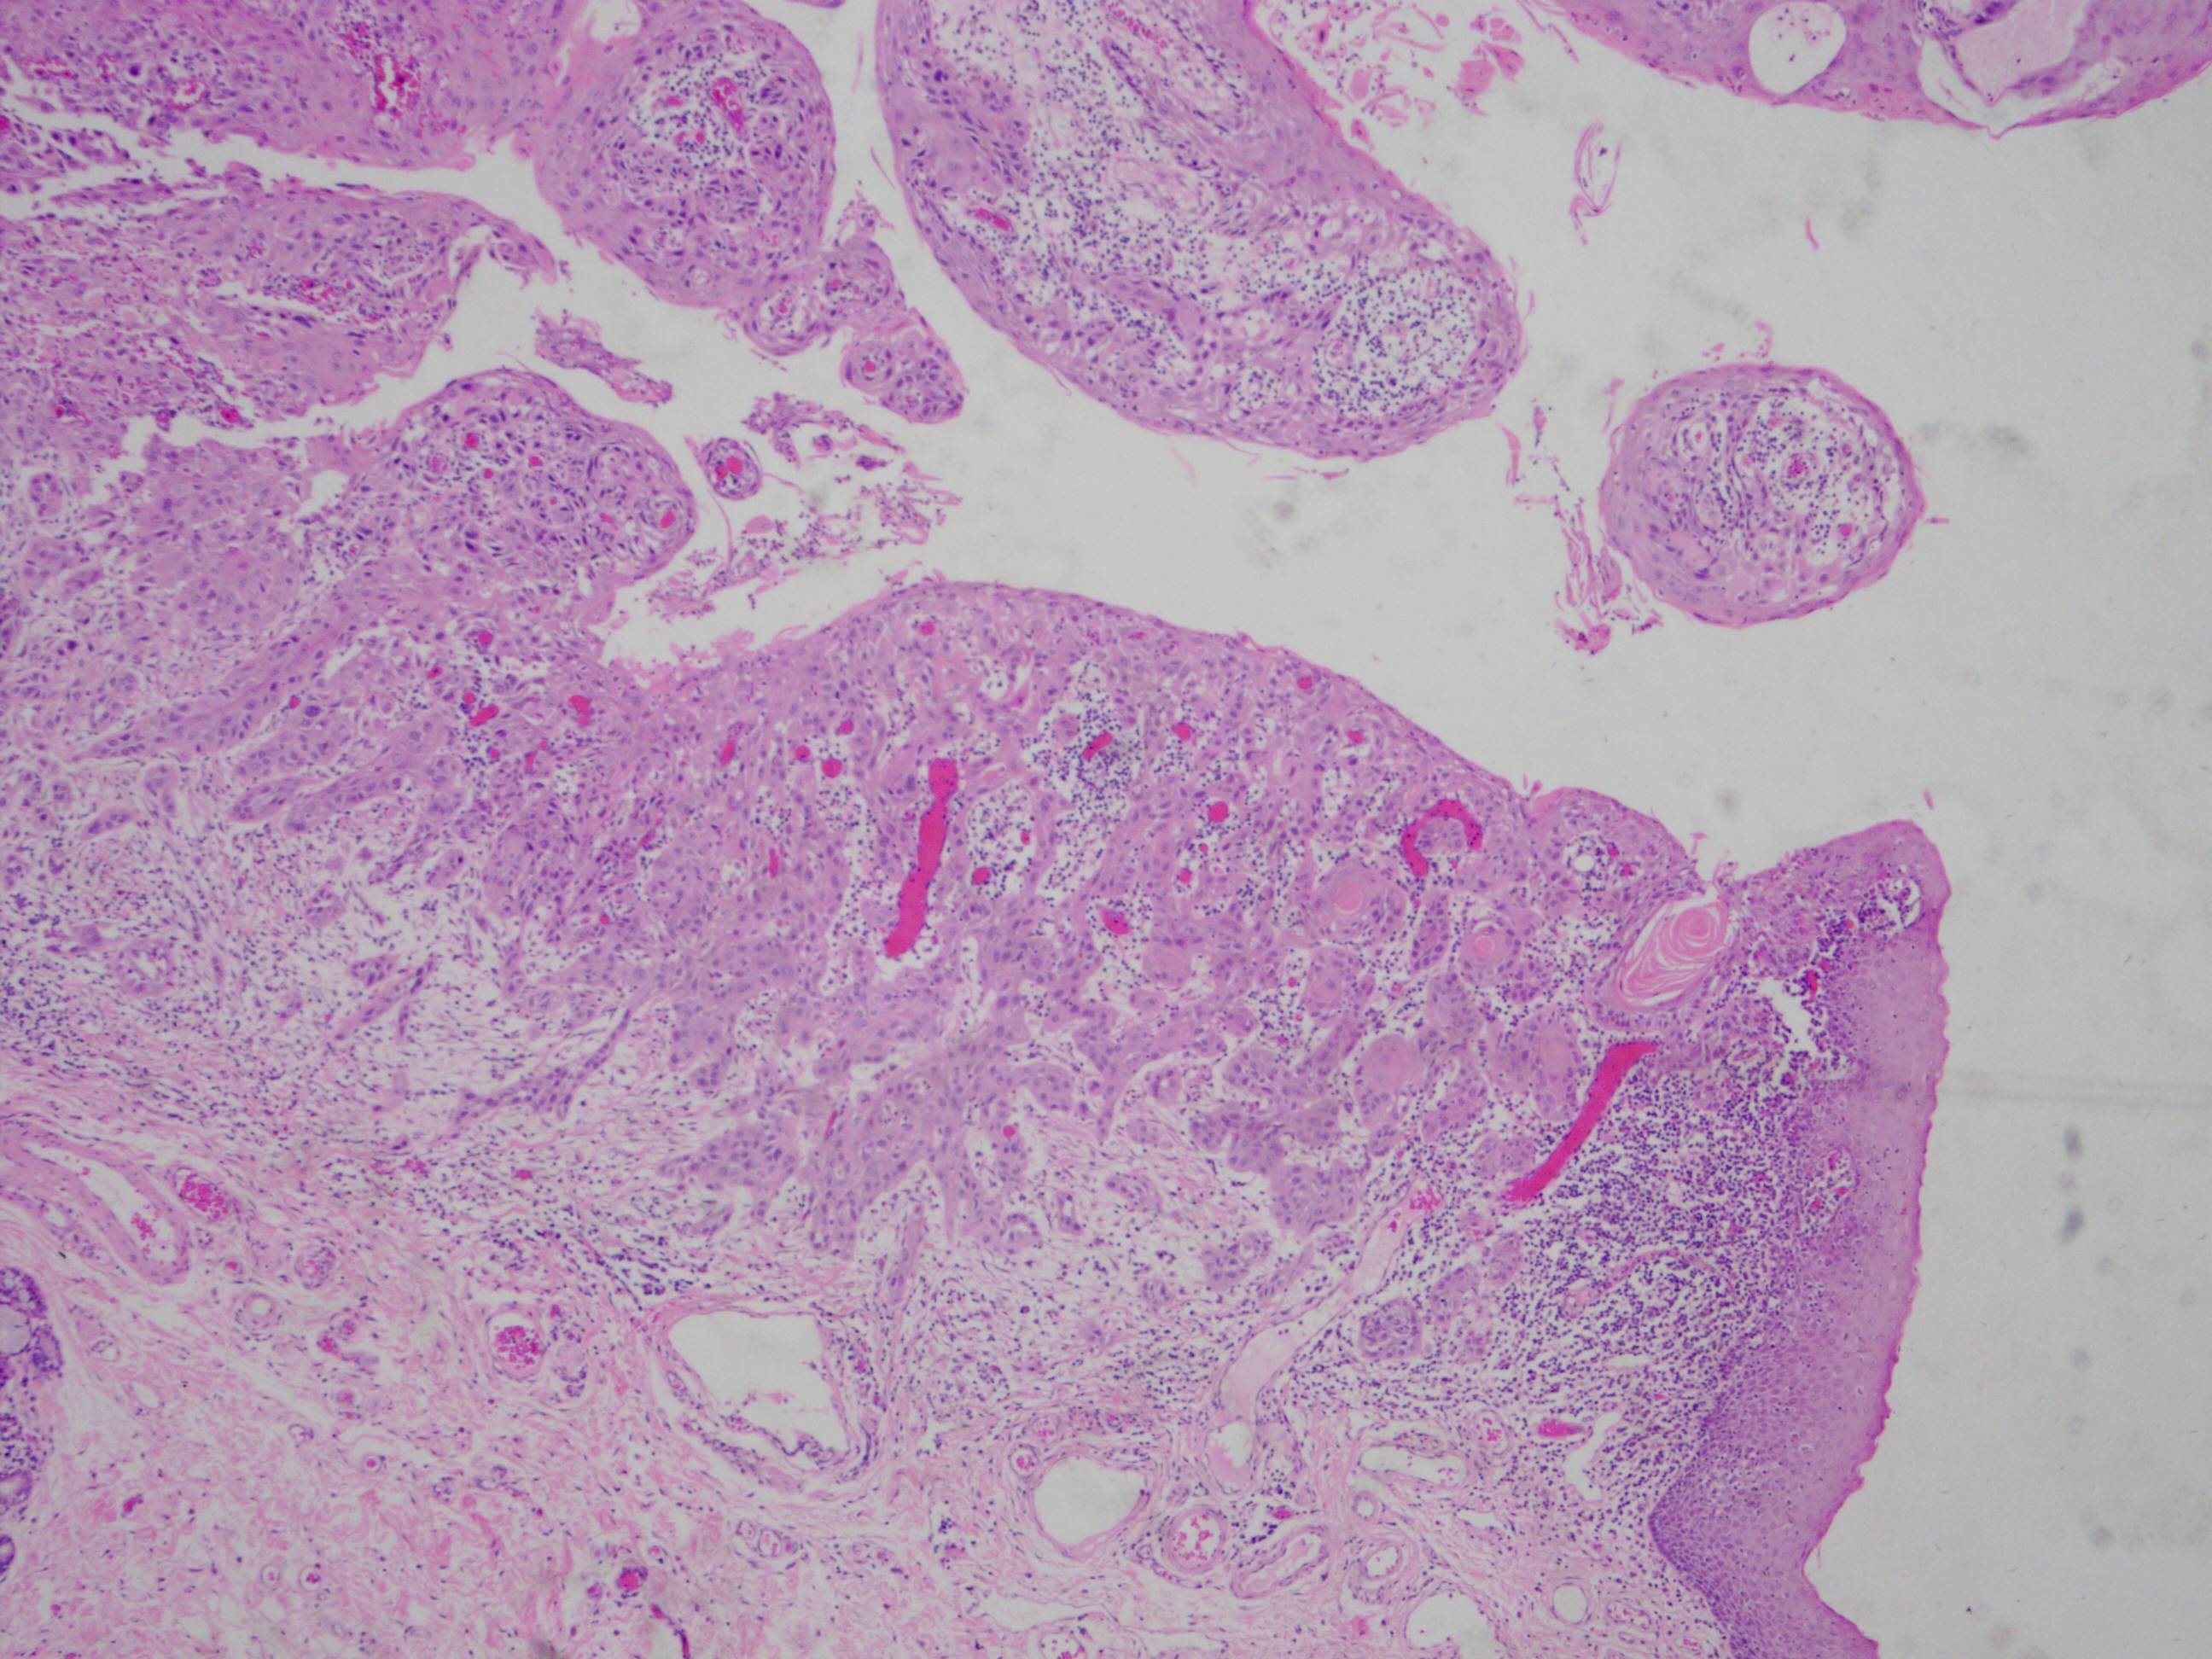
(H&E, total magnification 40×)
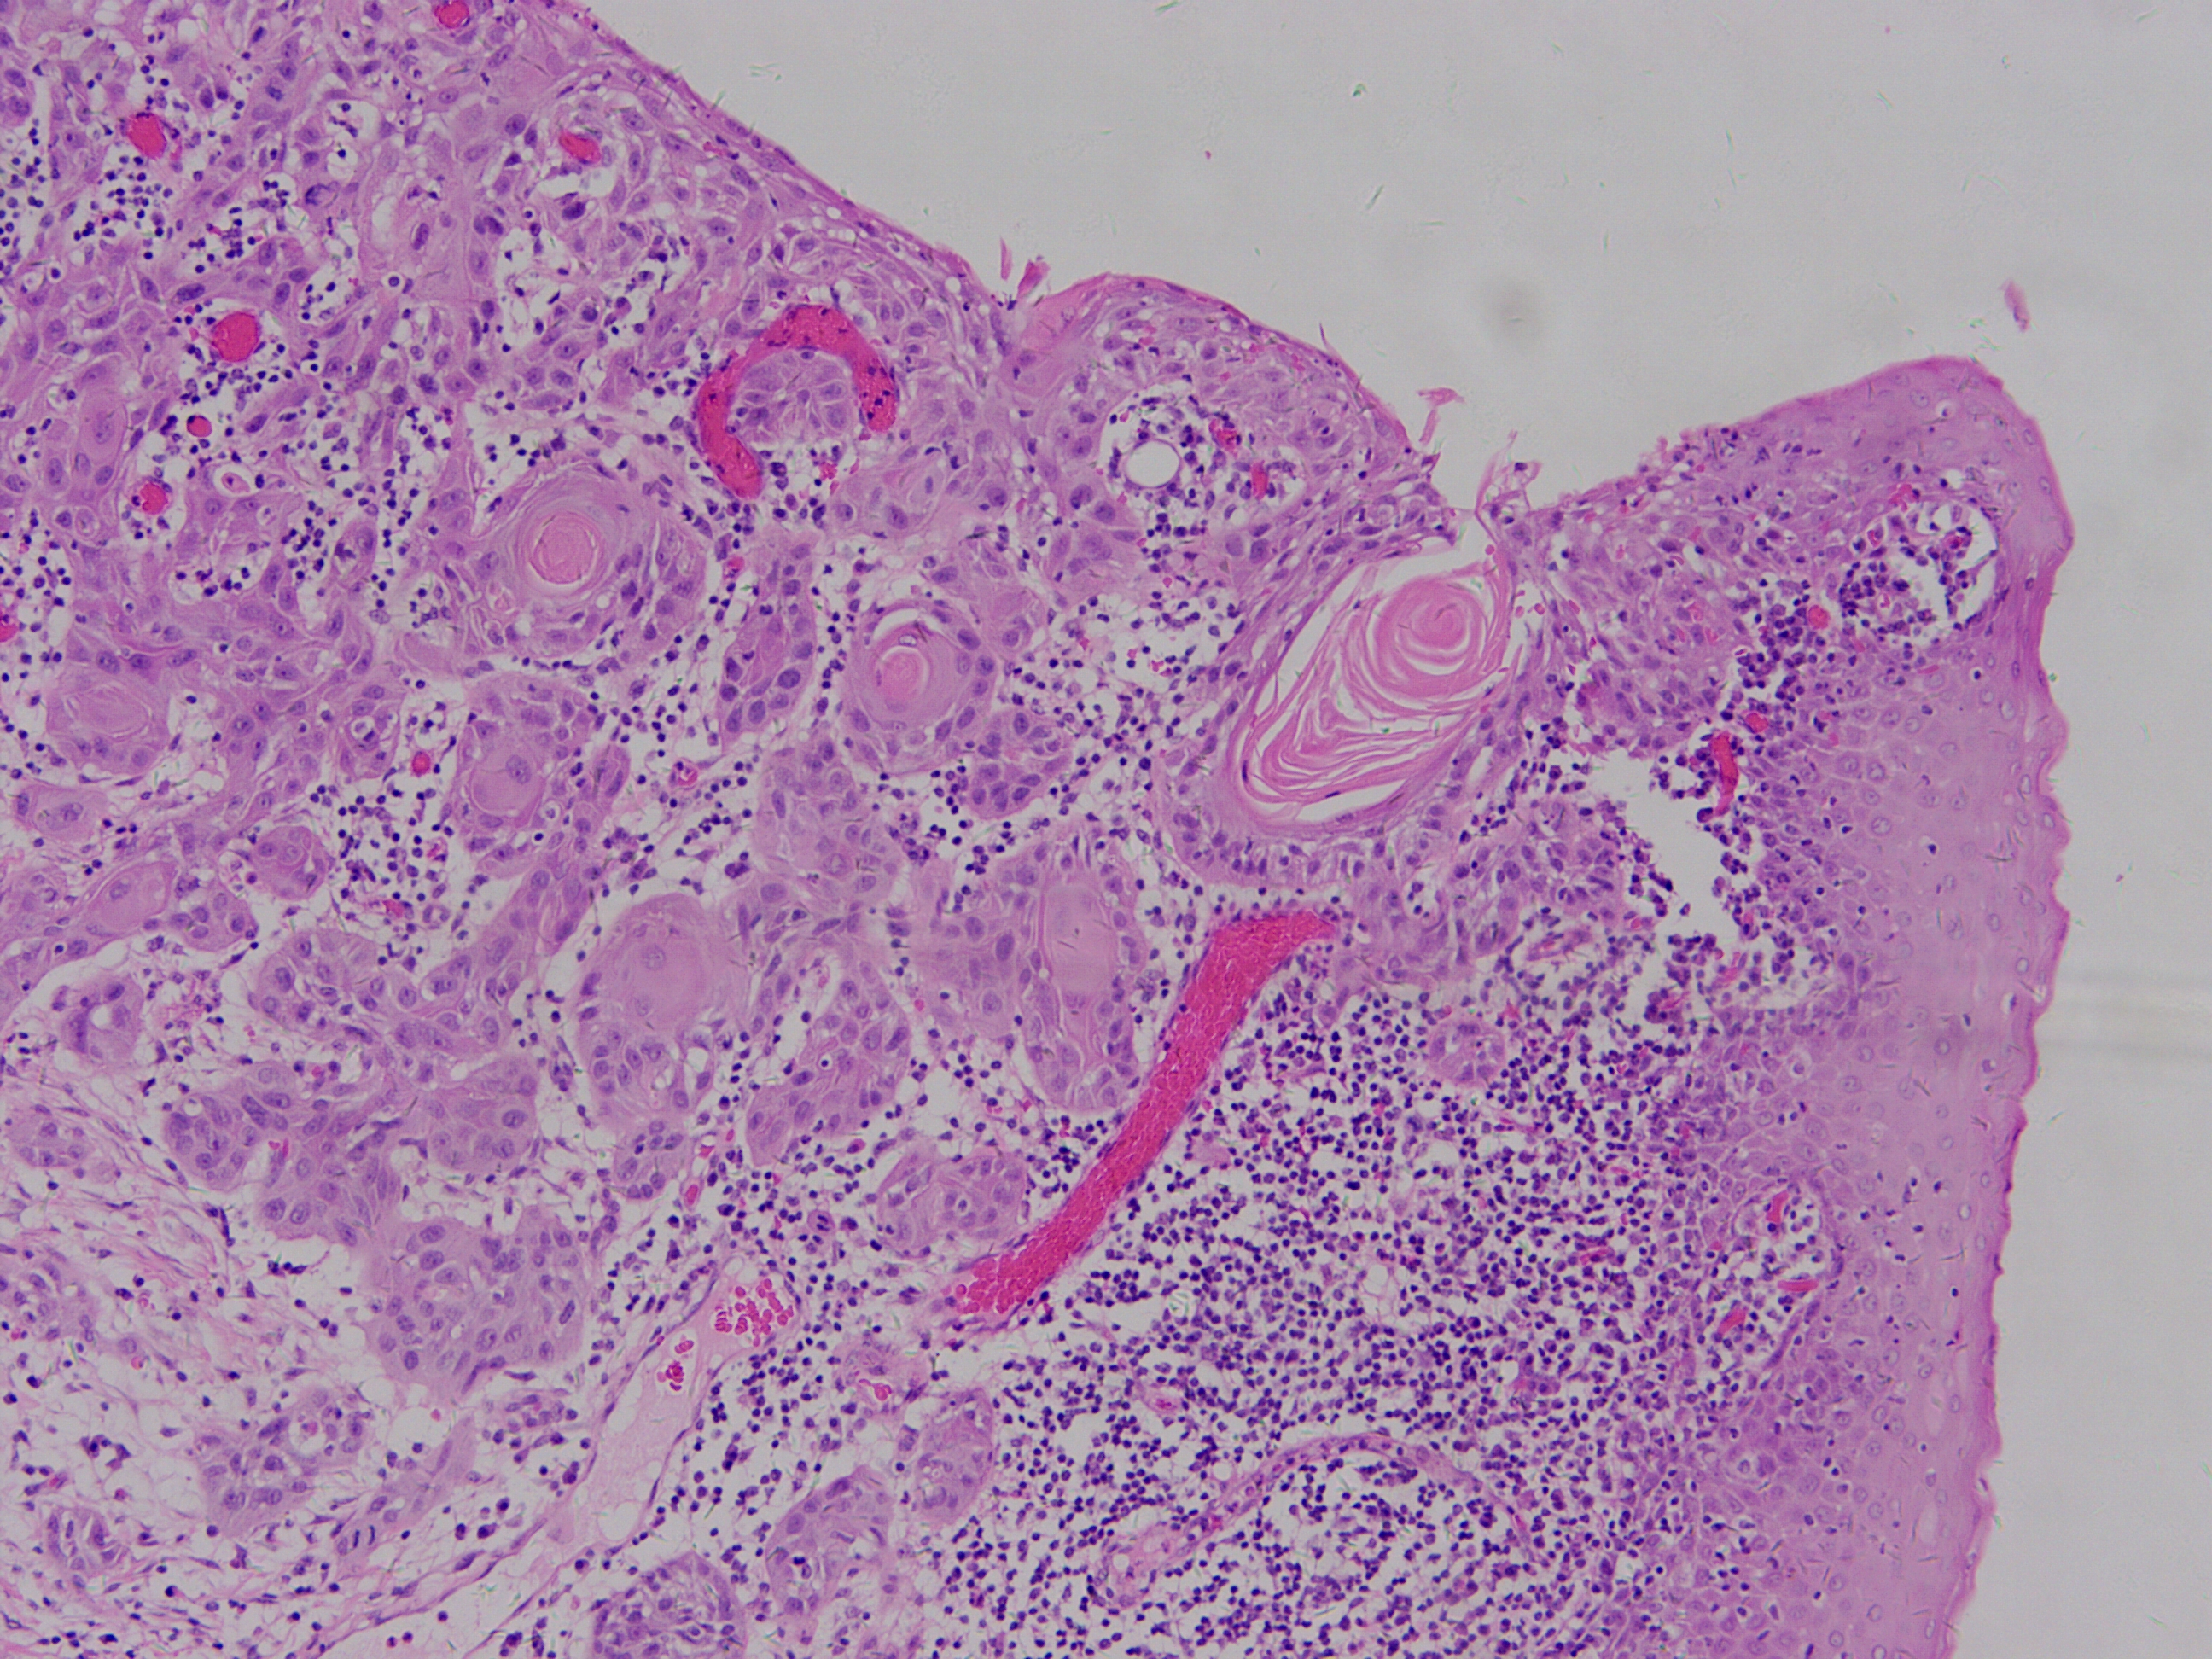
(H&E, total magnification 100×)
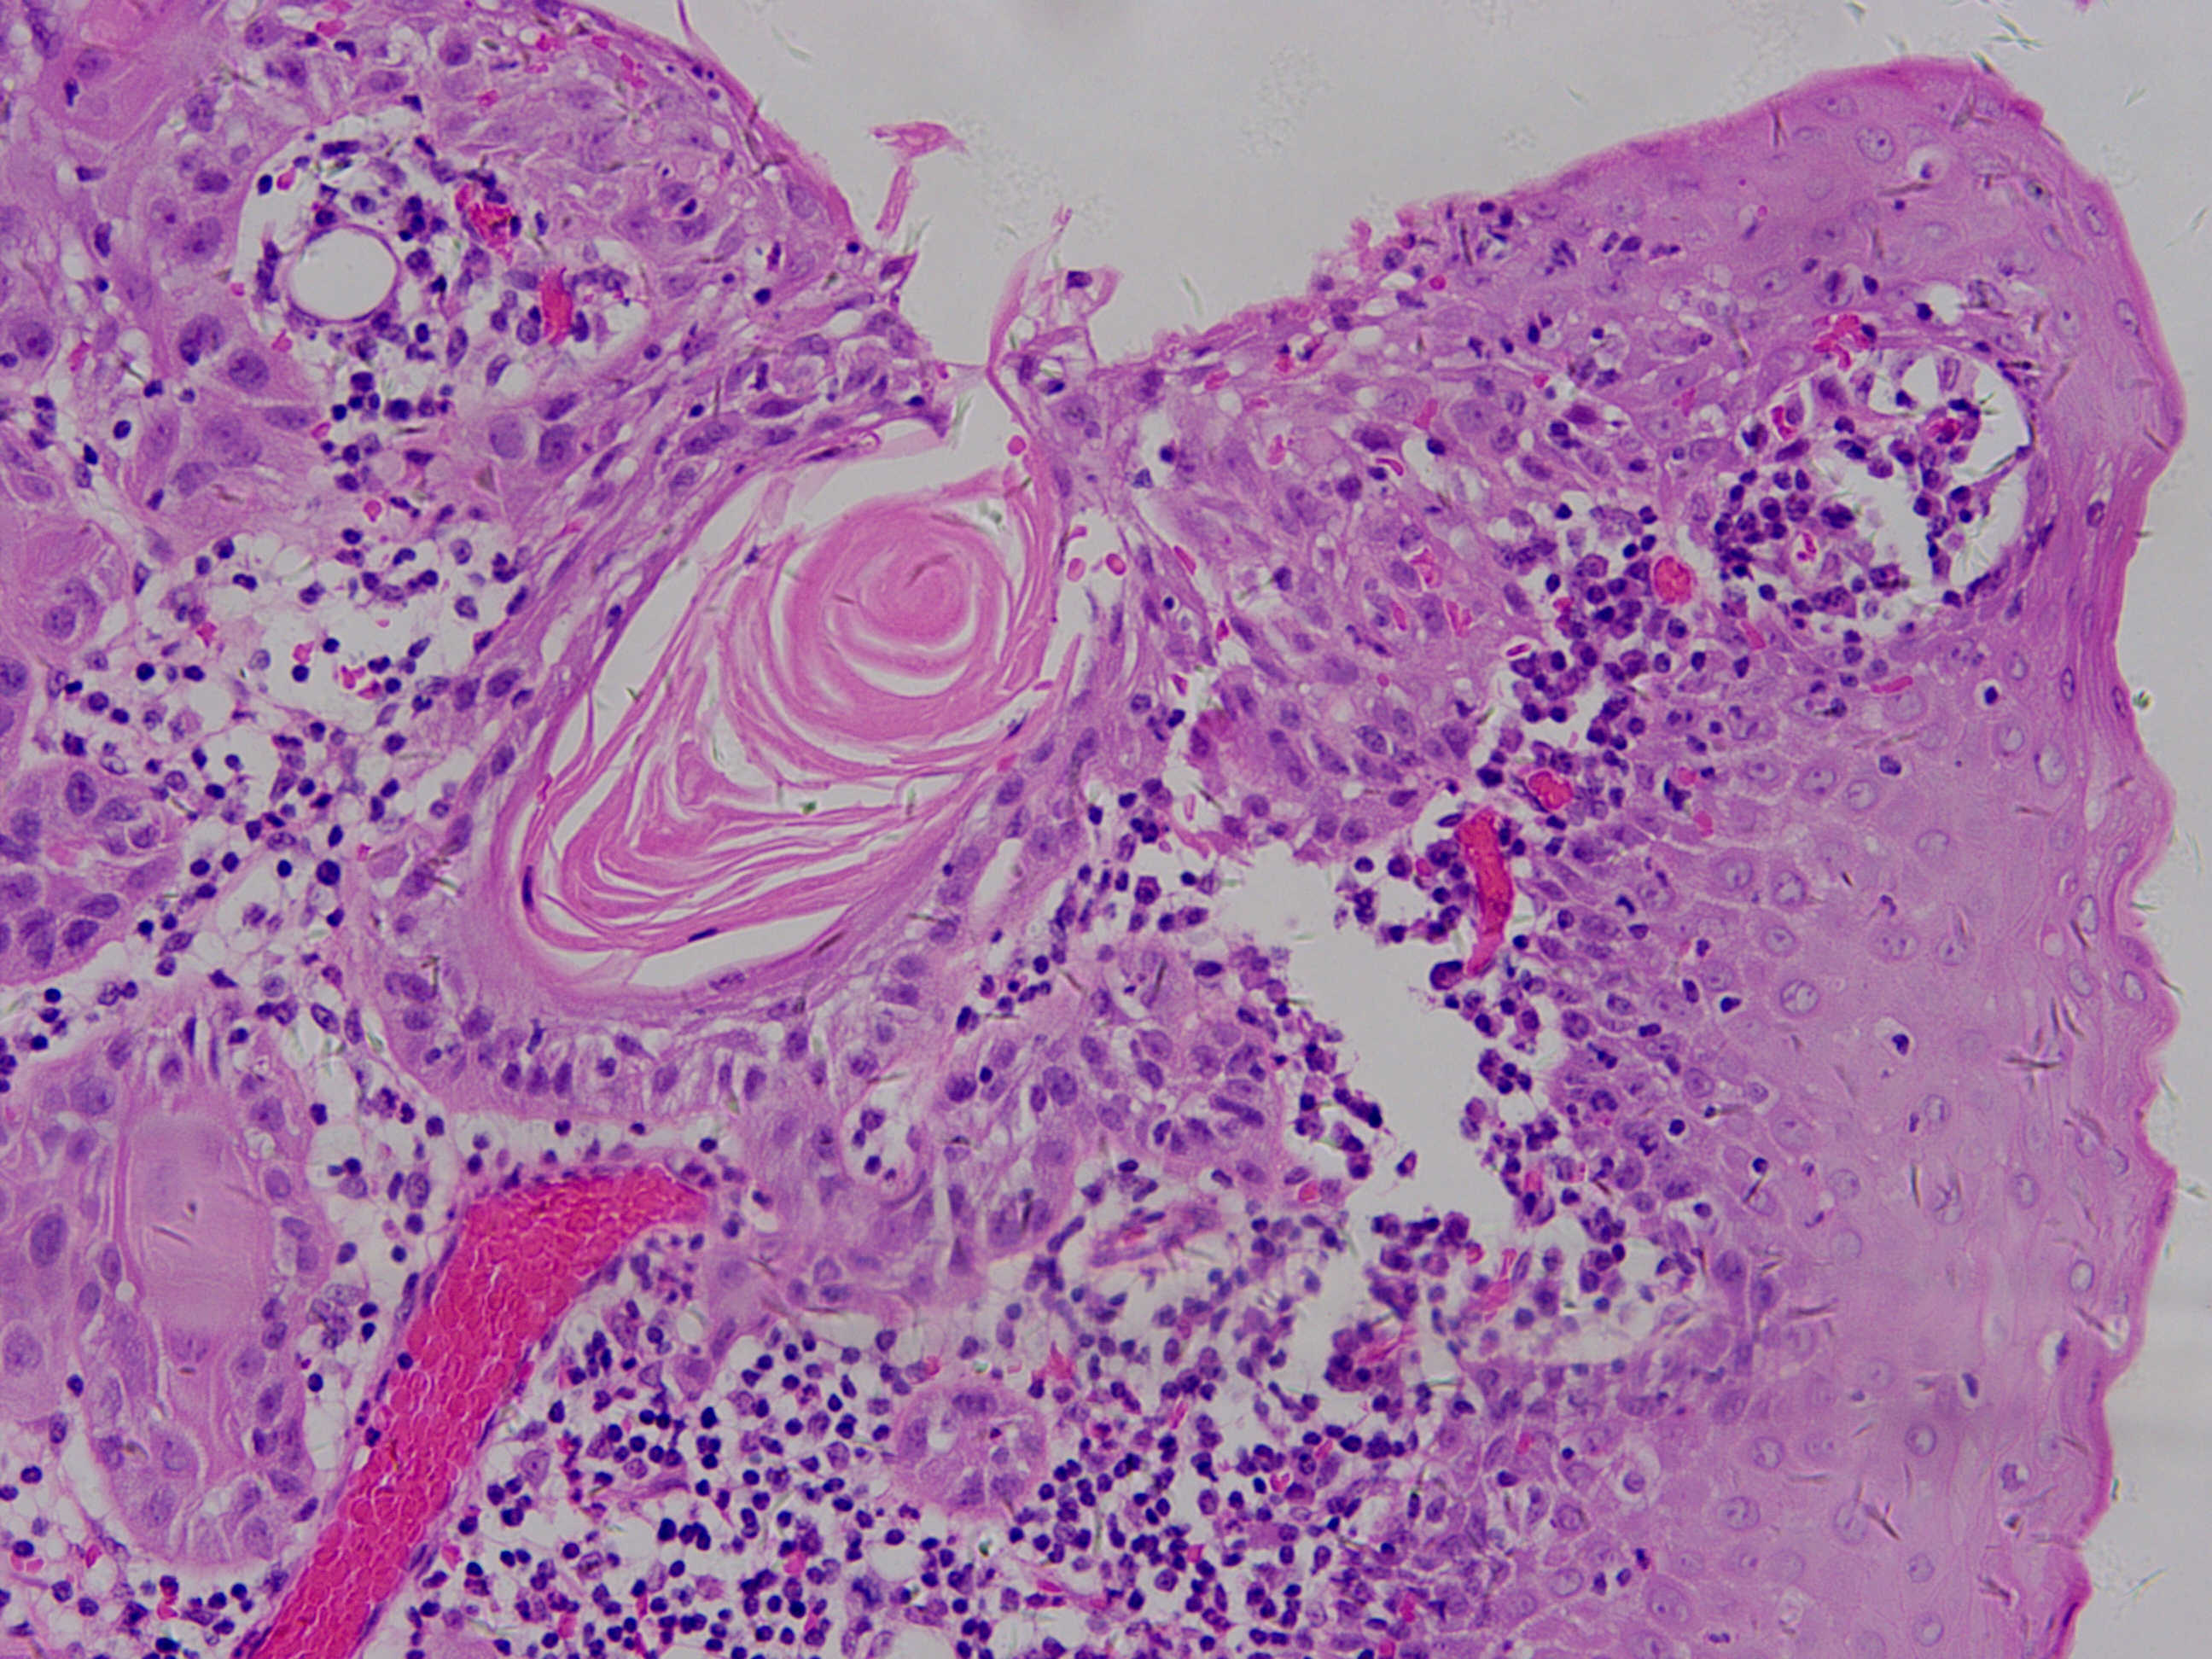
(H&E, total magnification 200×)
Formalin-fixed, paraffin-embedded tissue from the tongue, stained with H&E; three views of one area from the lesion.
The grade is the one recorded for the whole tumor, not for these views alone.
Diagnosis: squamous cell carcinoma
Histologic grade: moderately differentiated